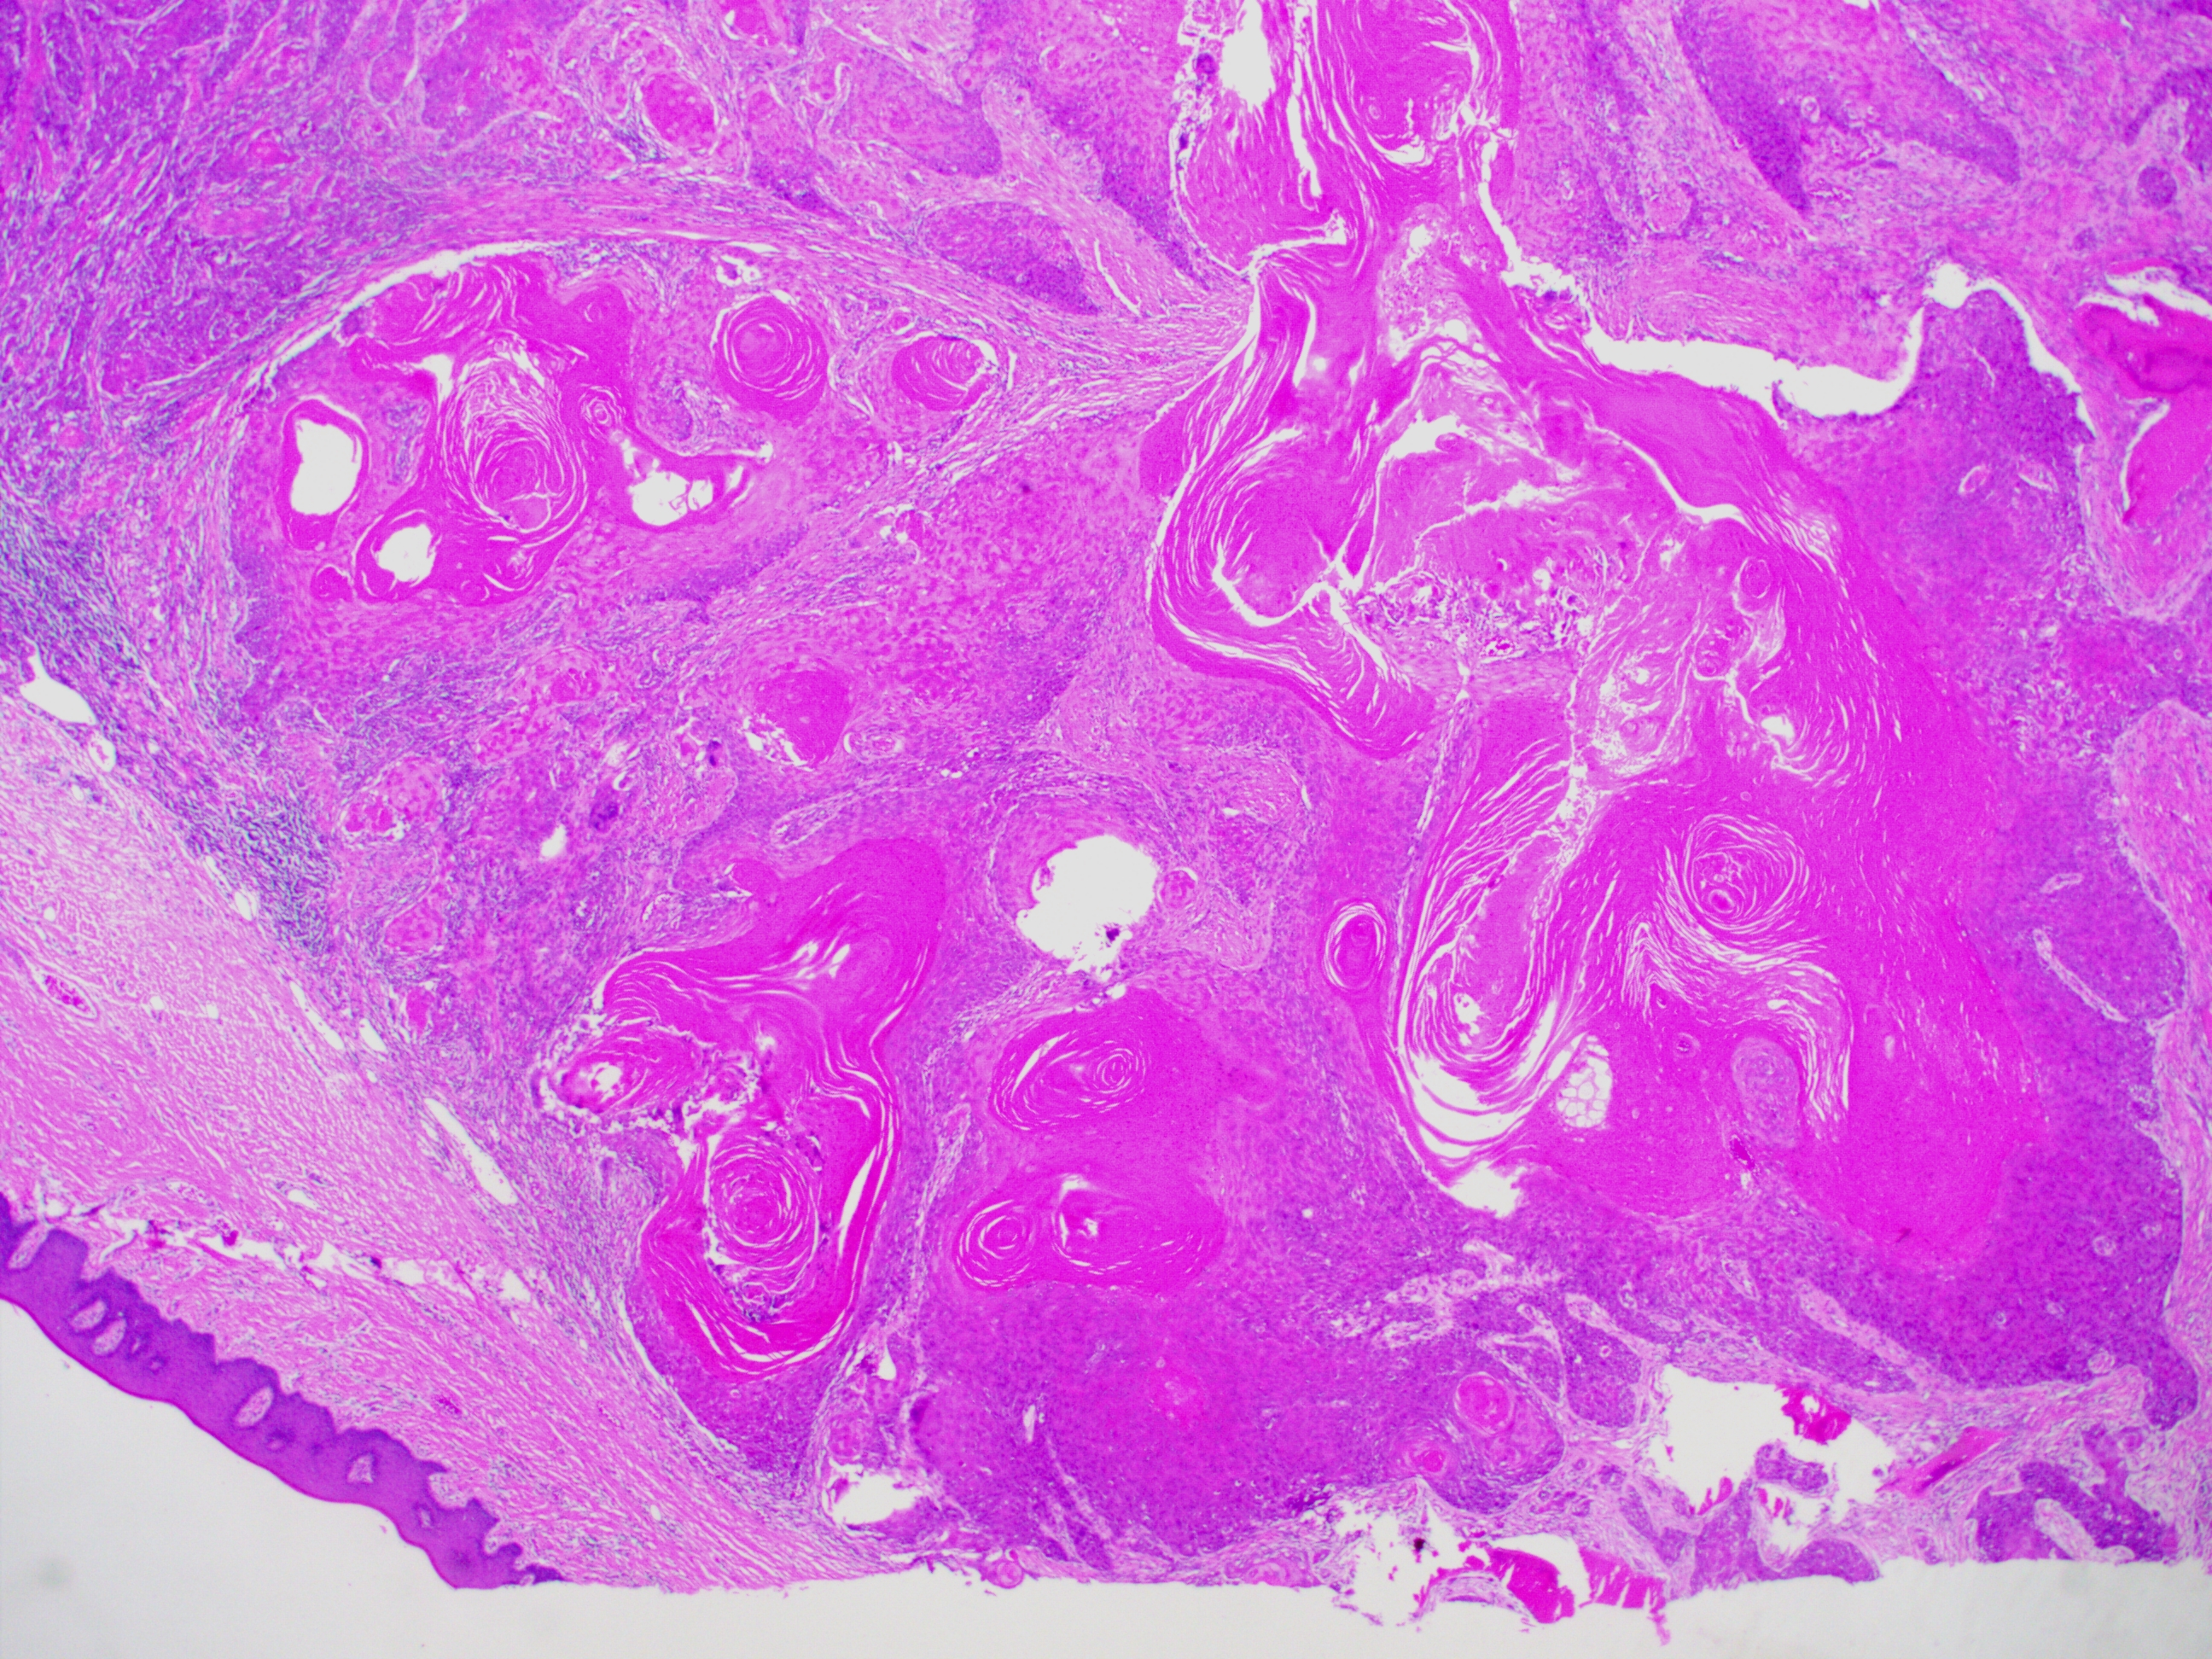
Image 1: H&E stain, original magnification ×20.
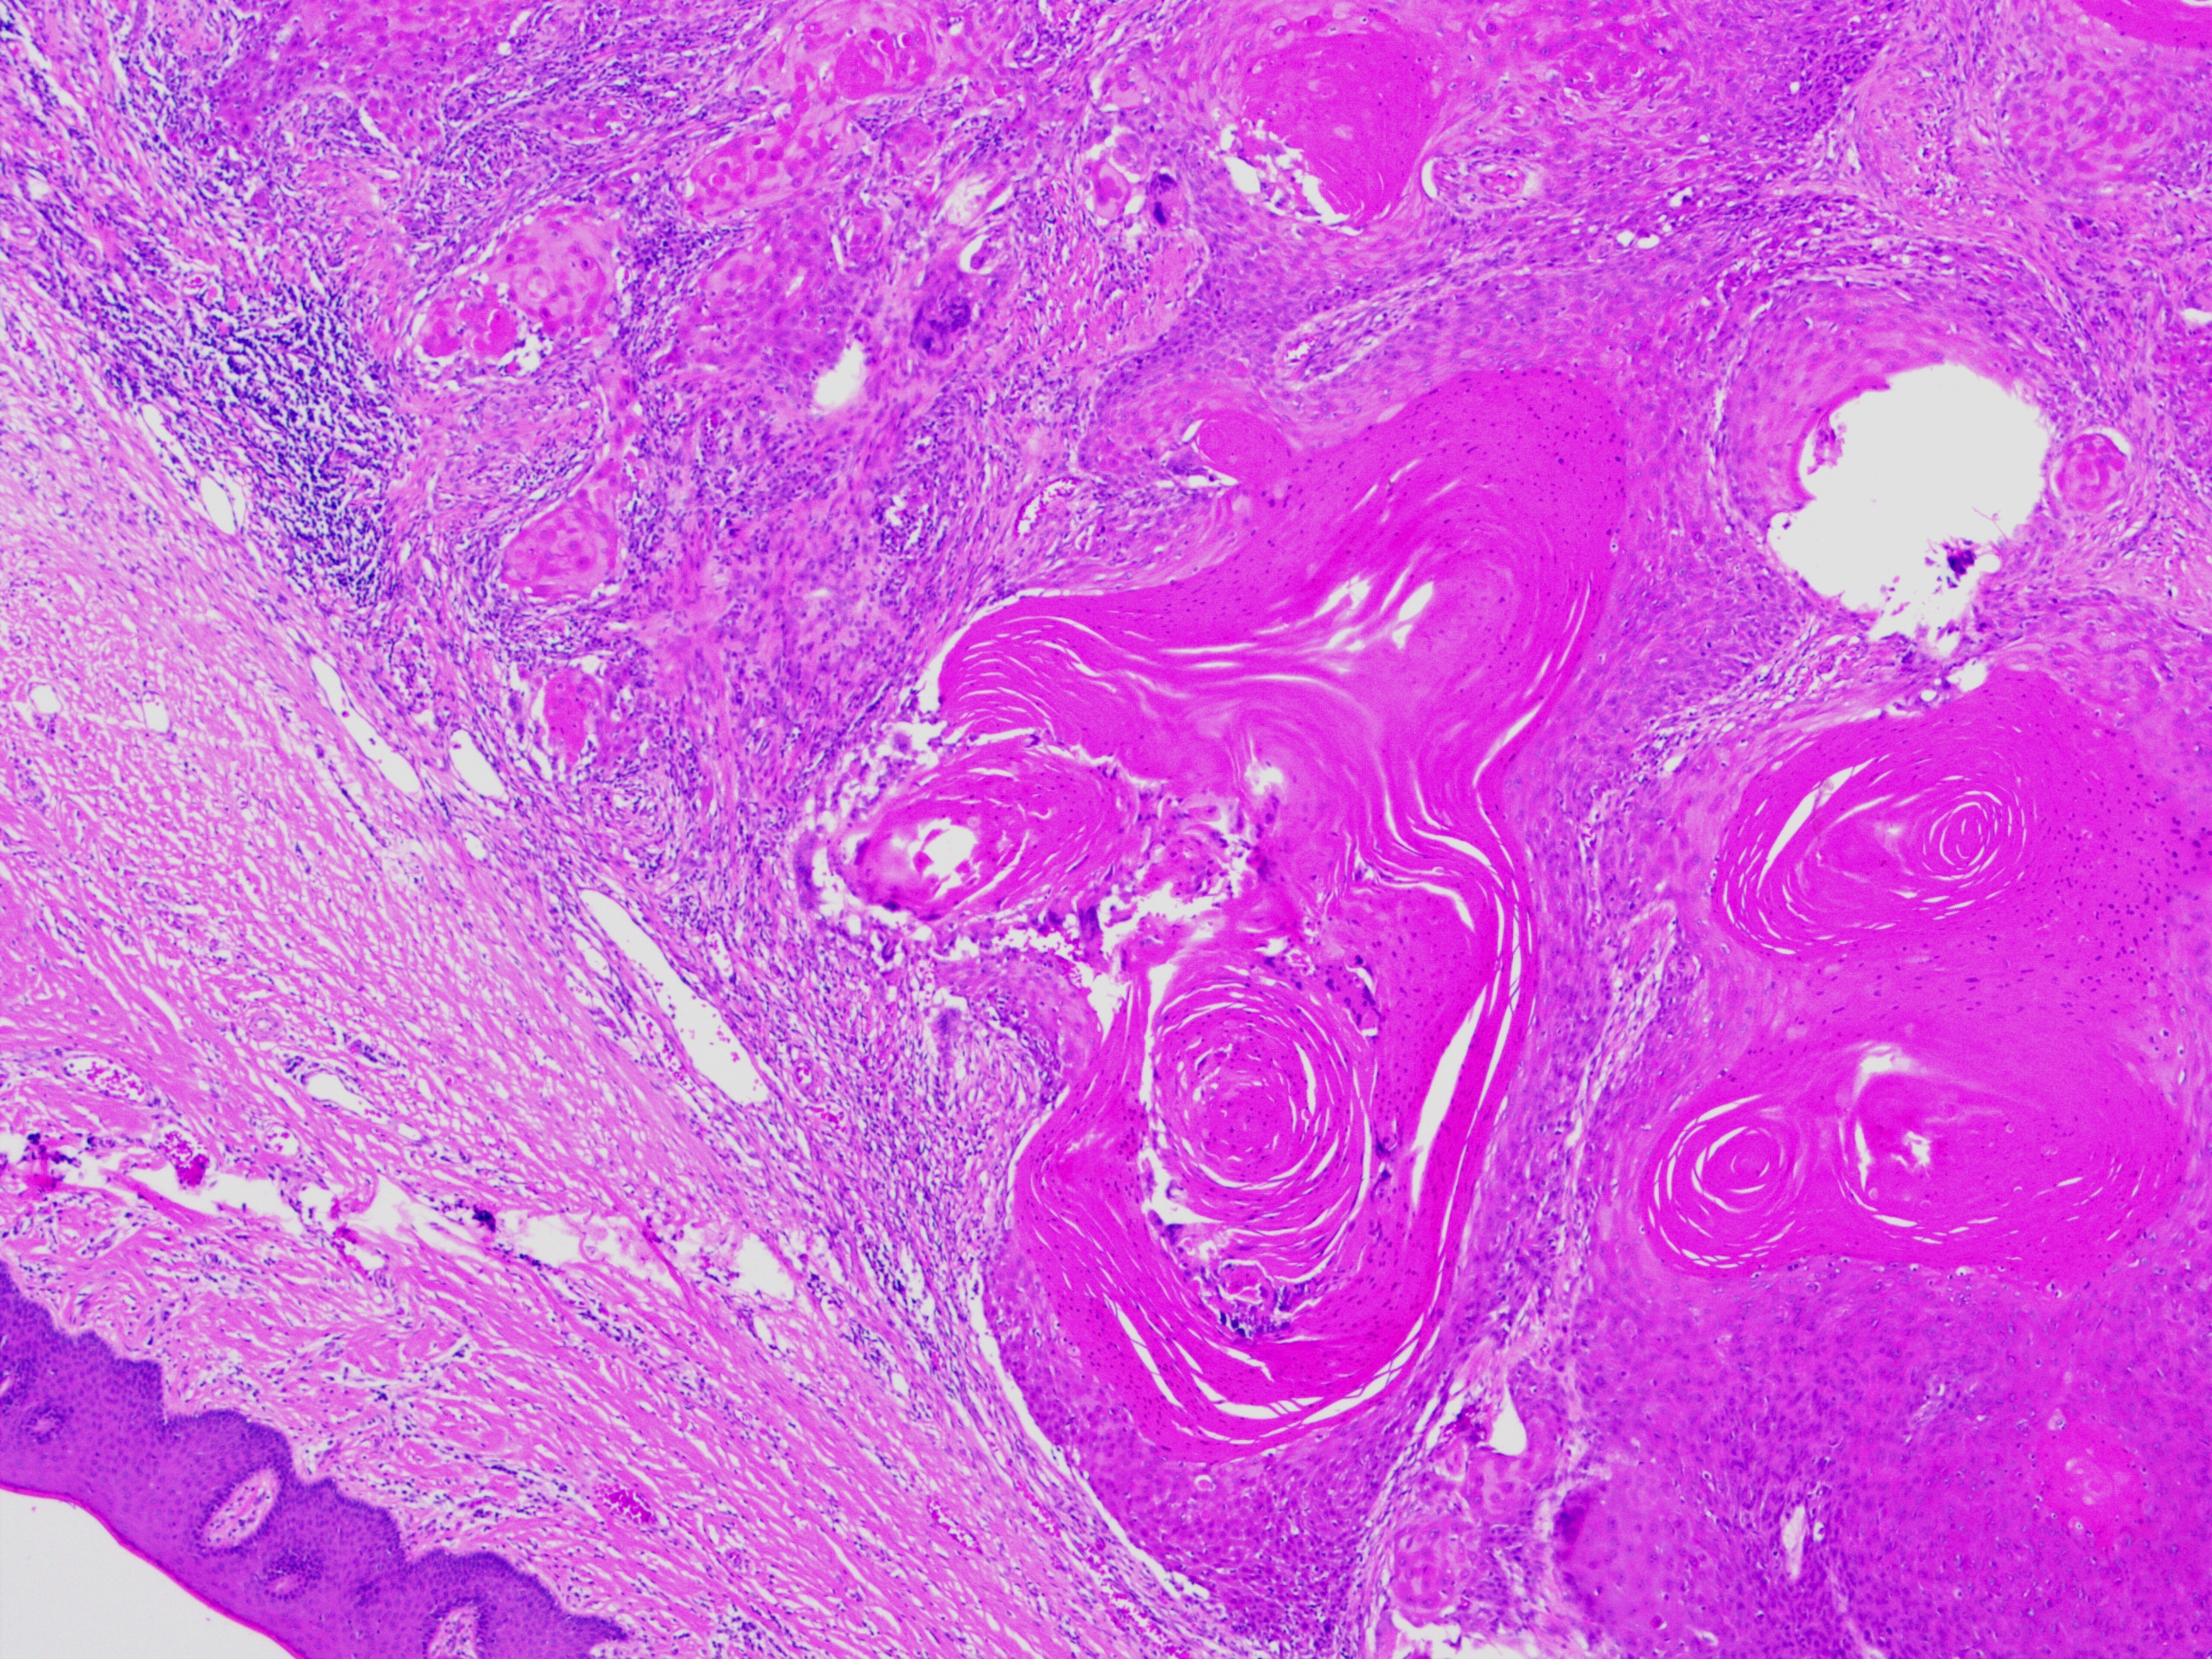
Image 2: H&E stain, original magnification ×40.
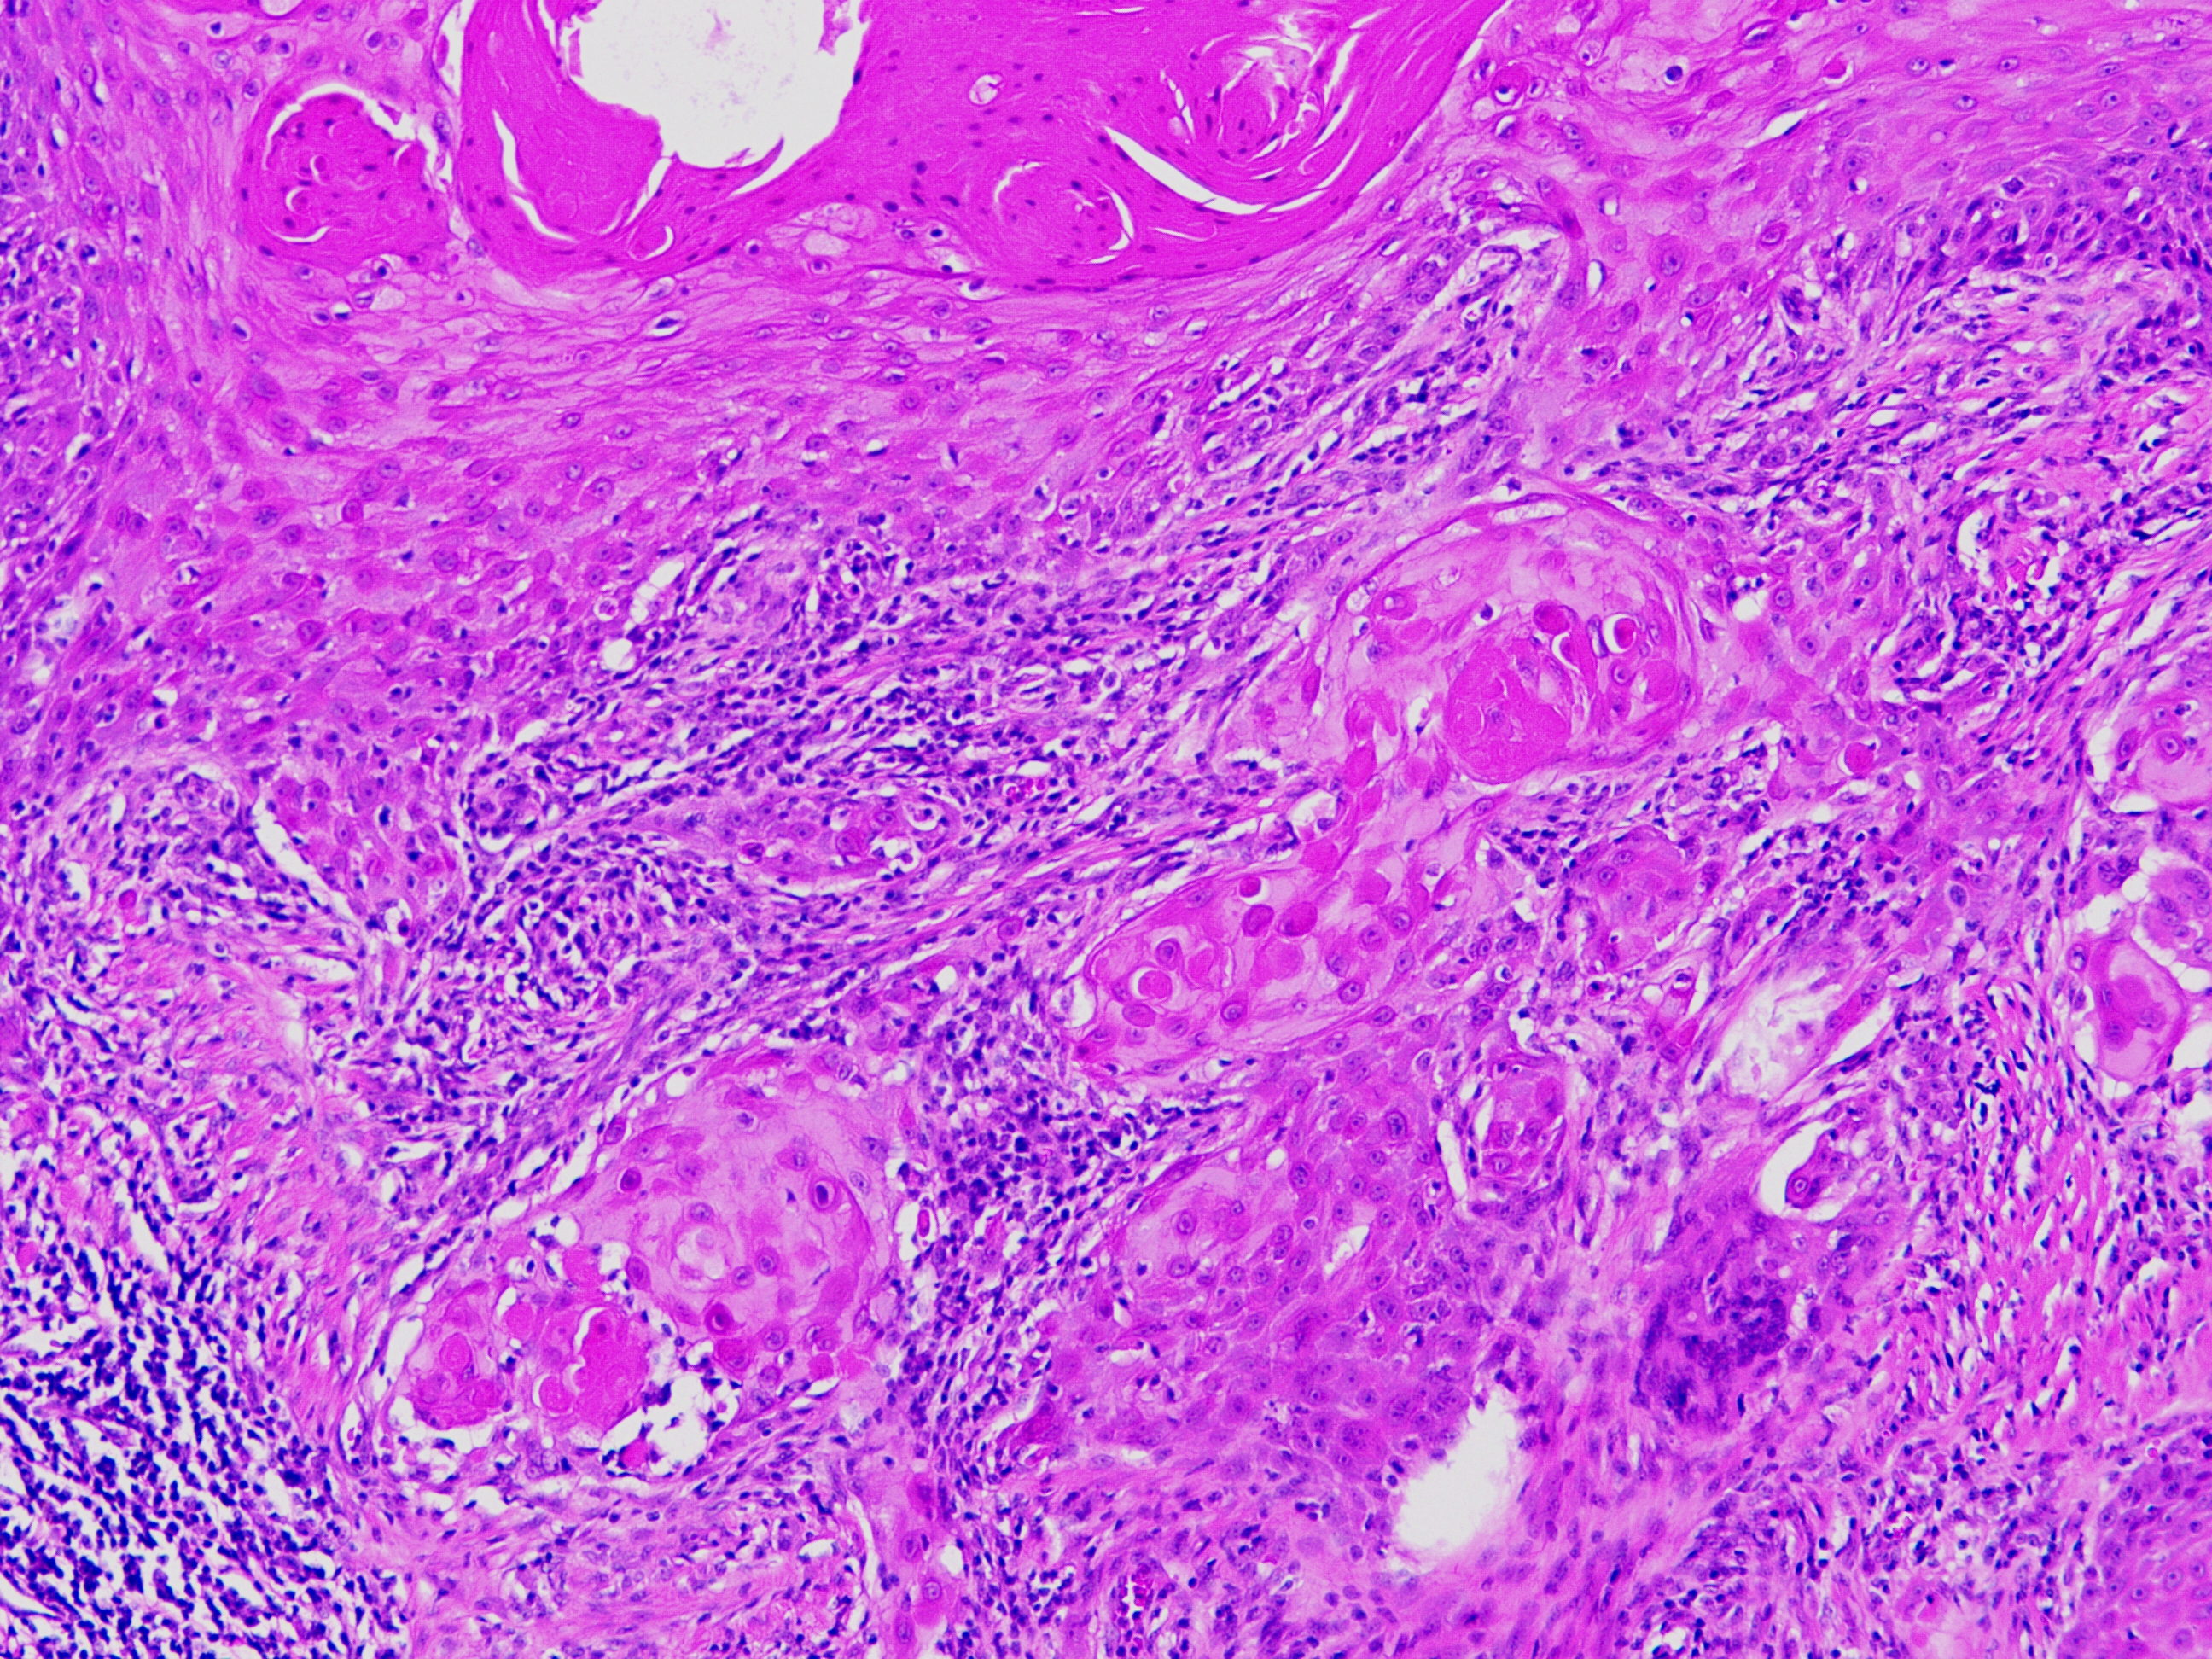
Image 3: H&E stain, original magnification ×100.
Formalin-fixed, paraffin-embedded tissue from the gingiva or jaw, stained with H&E; three microscope photos from the tumor.
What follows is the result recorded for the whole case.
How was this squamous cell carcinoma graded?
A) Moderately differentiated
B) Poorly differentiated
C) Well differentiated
Answer: A) Moderately differentiated.